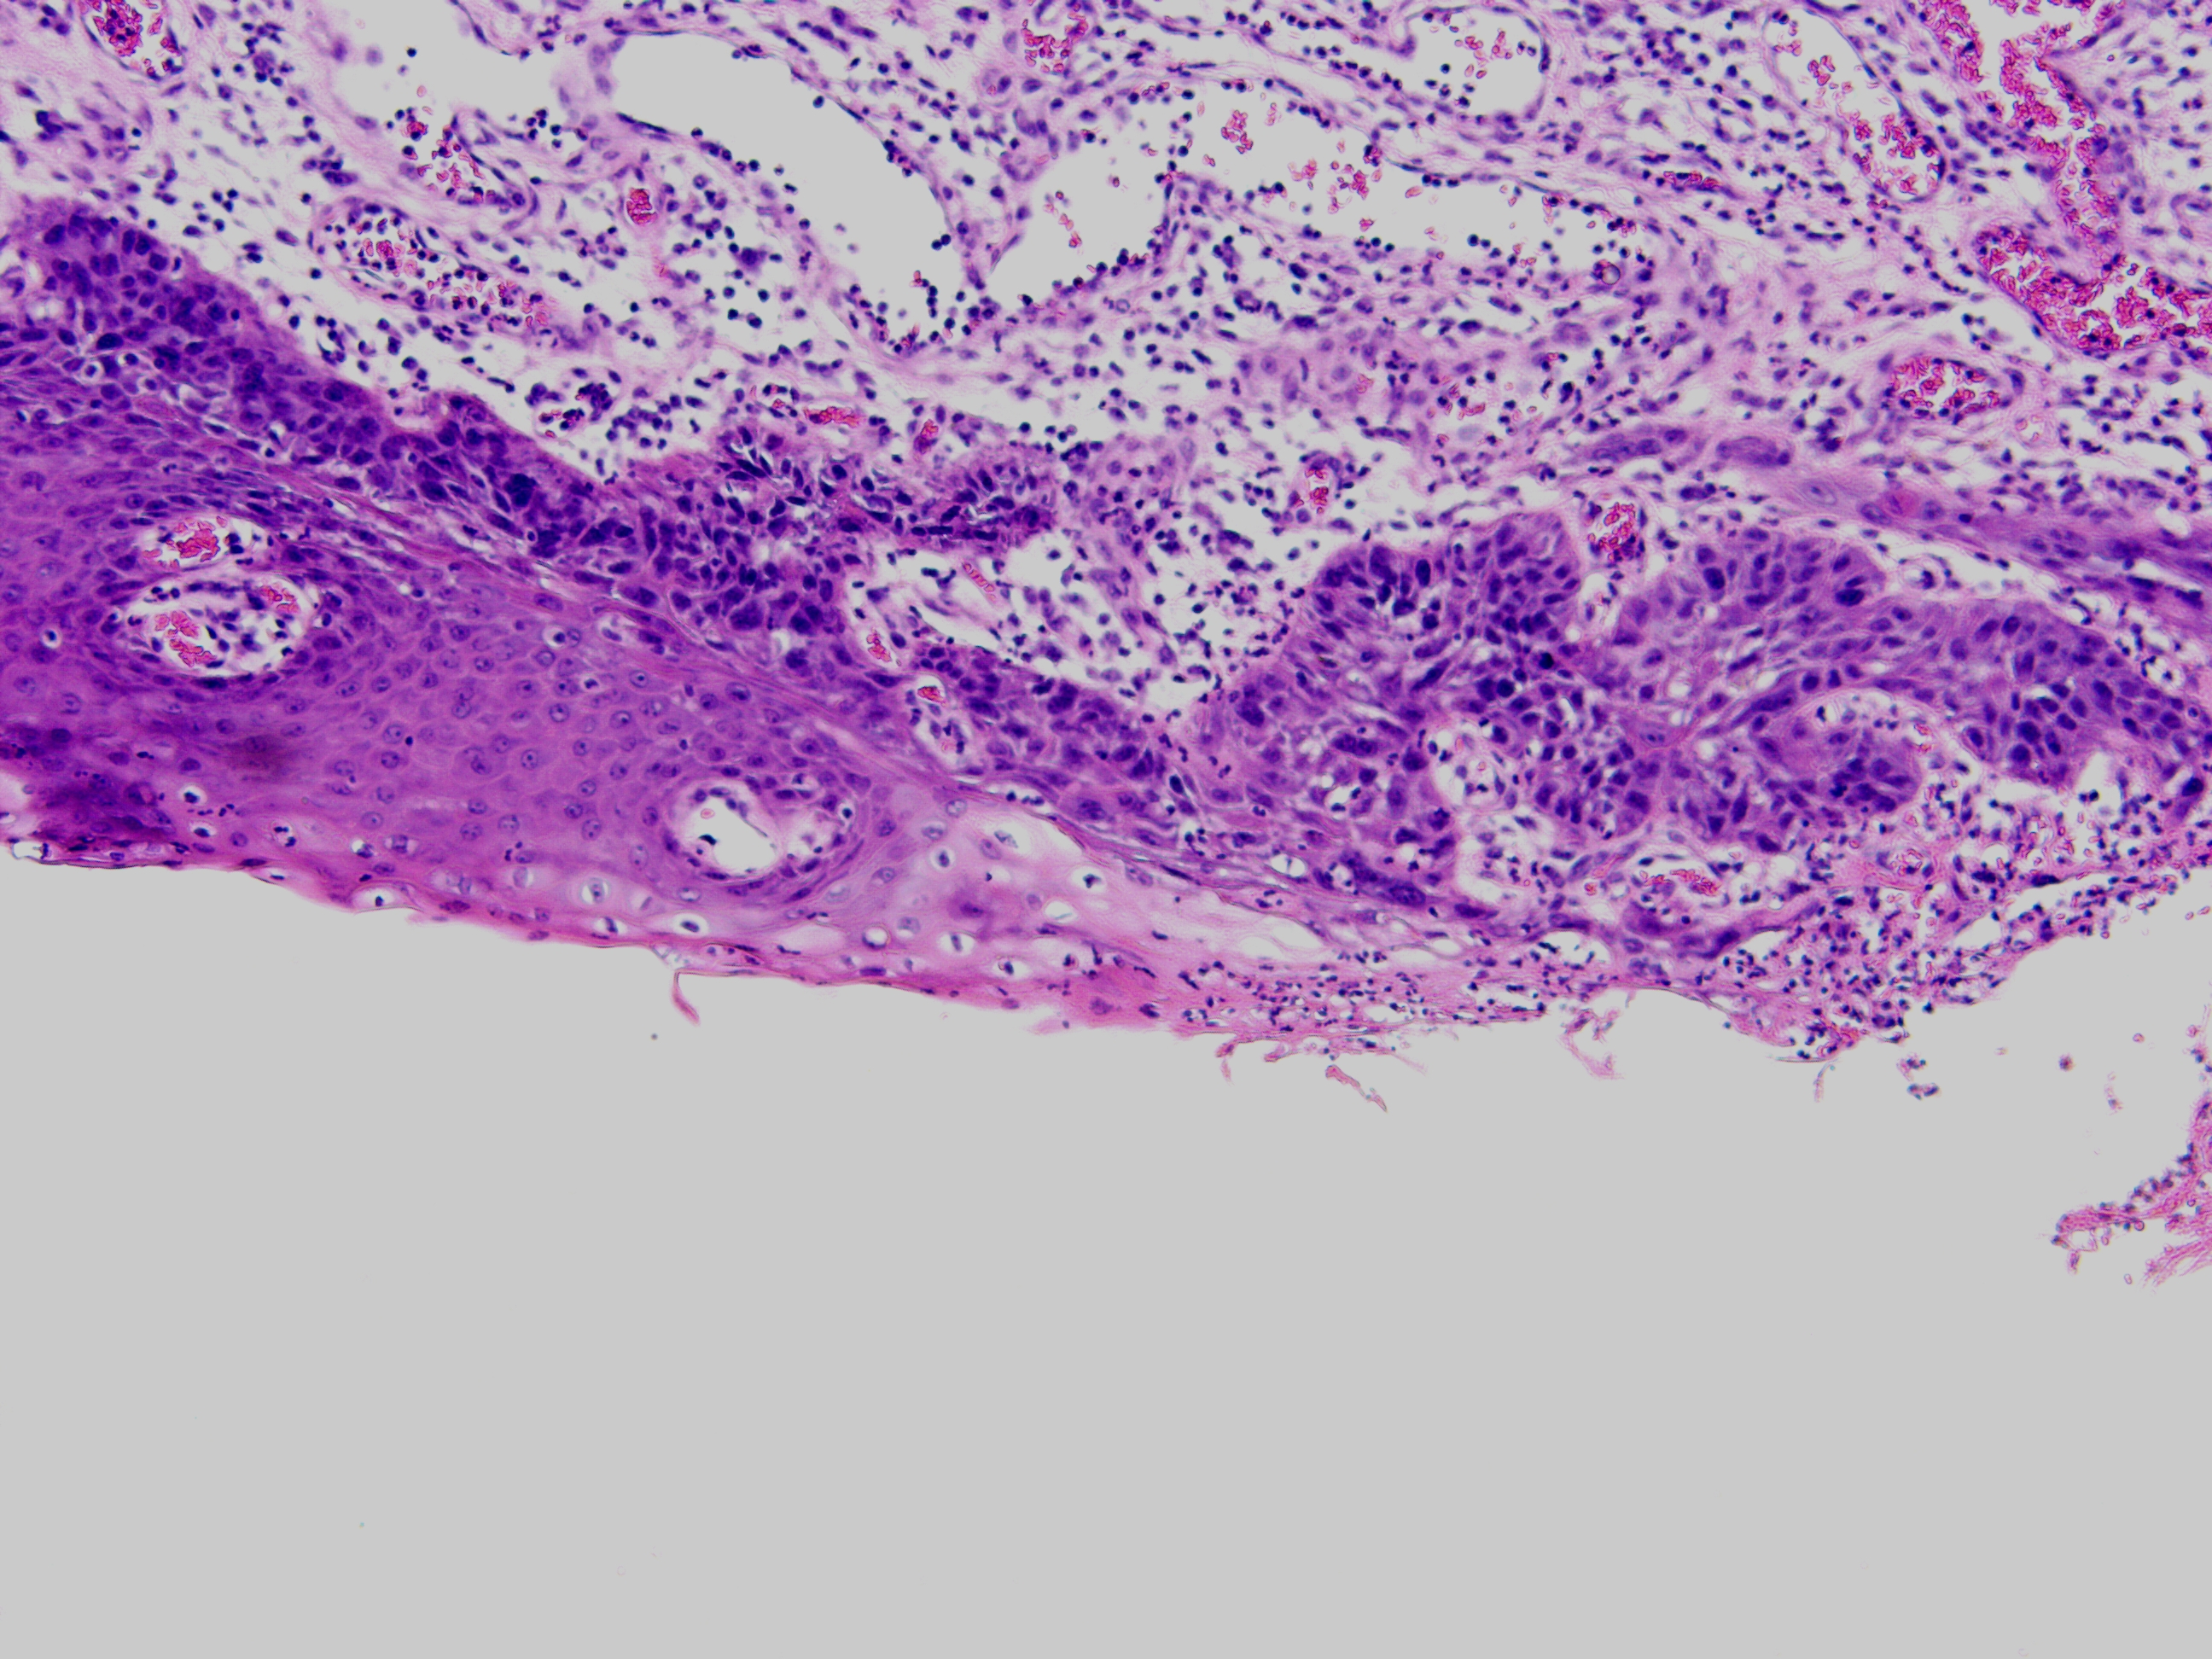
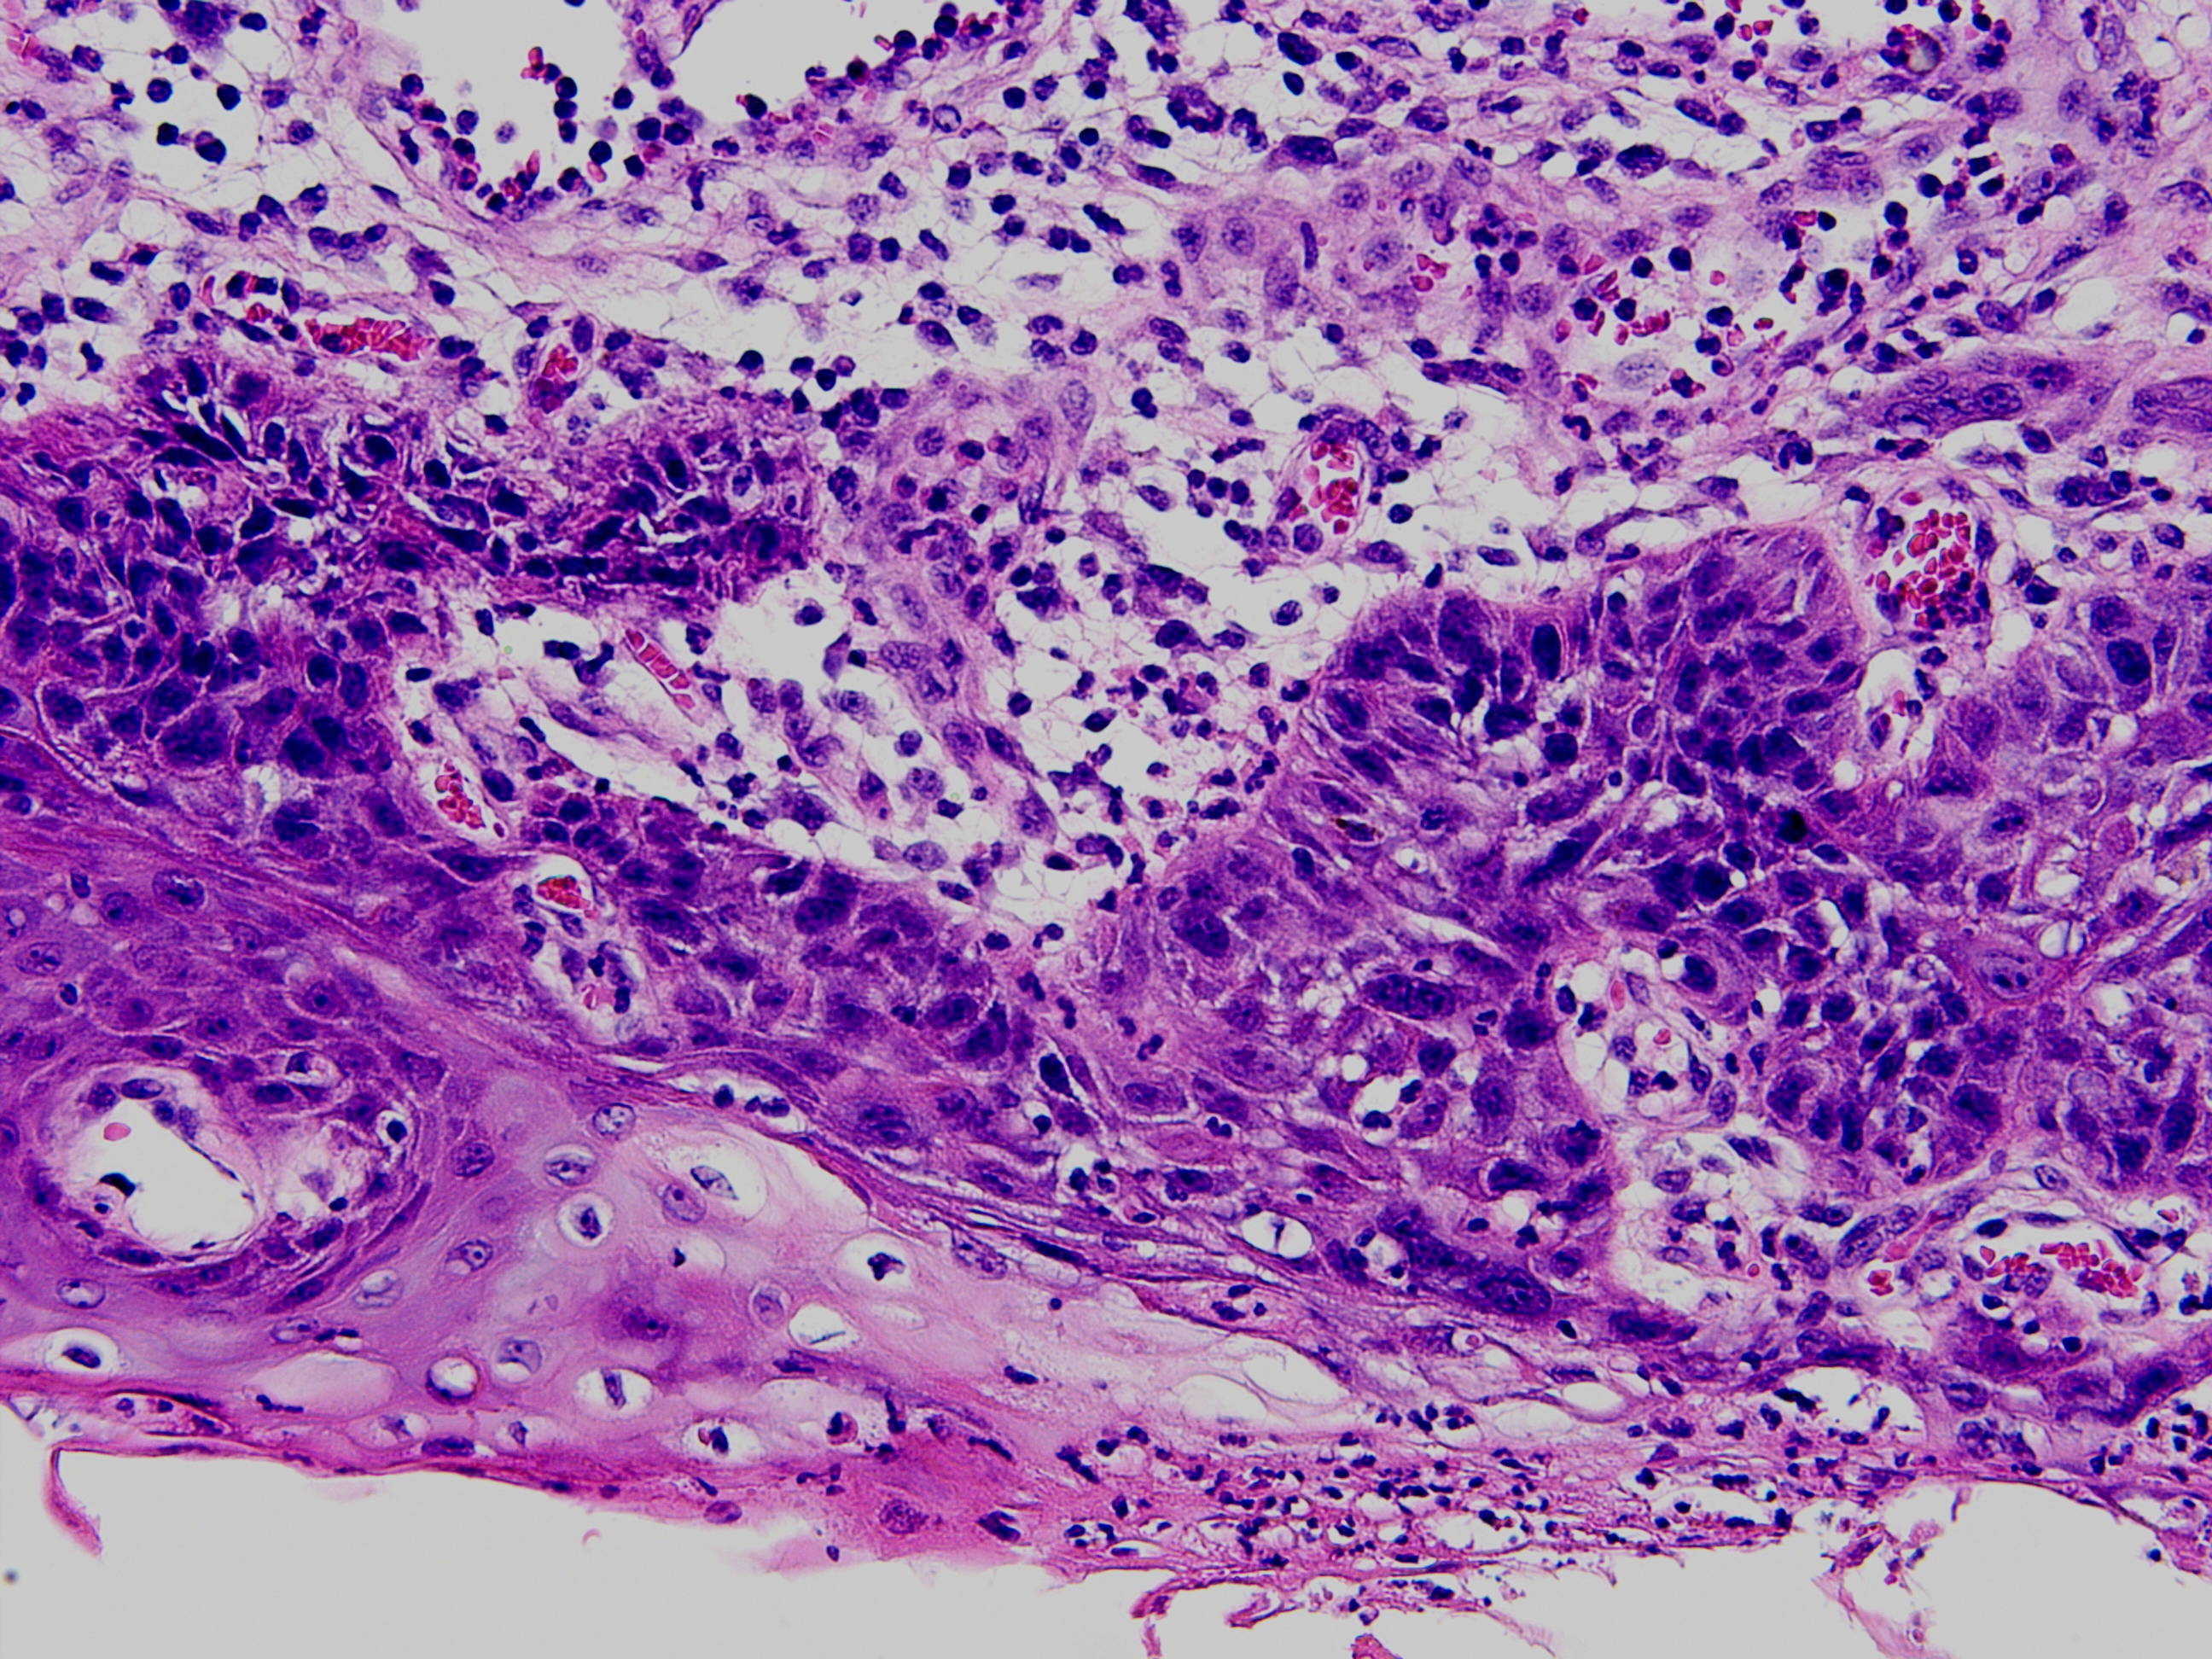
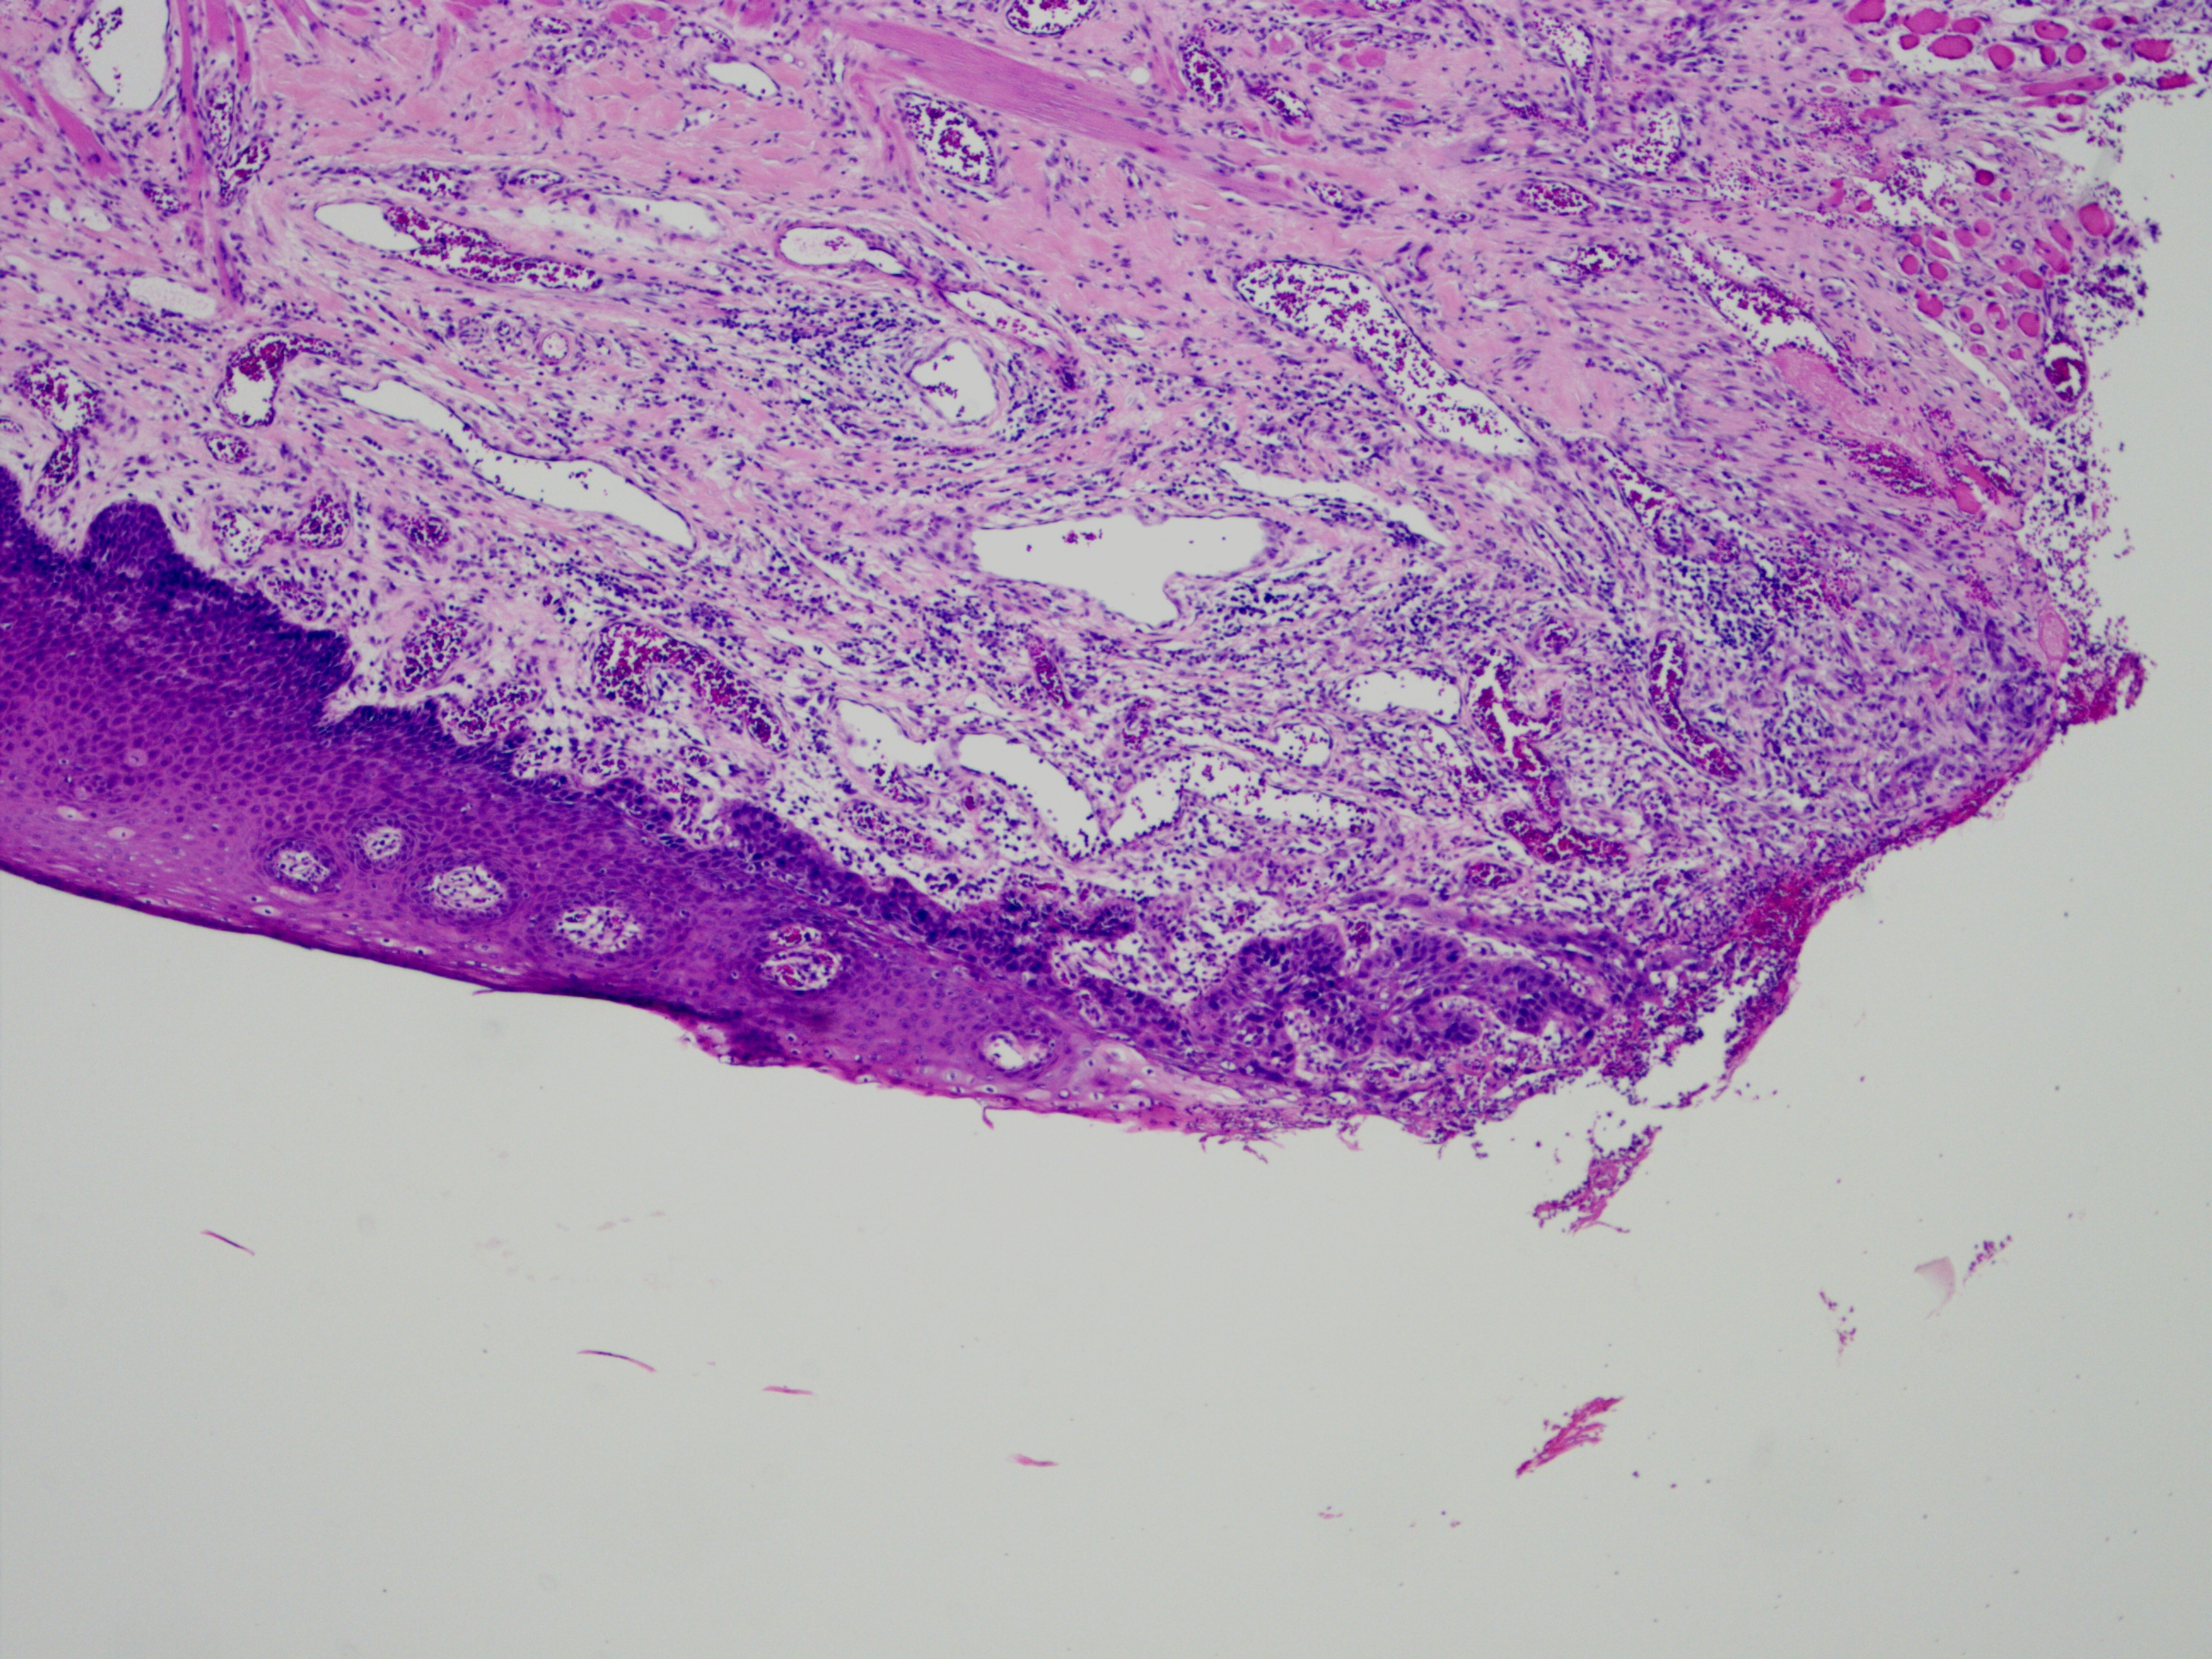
Formalin-fixed, paraffin-embedded tissue from the tongue, stained with H&E; three microscope photos from the tumor at ×100, ×200 and ×40, in that order.
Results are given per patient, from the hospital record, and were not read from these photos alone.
{"diagnosis": "squamous cell carcinoma", "differentiation": "well differentiated", "recorded_in_chart": {"vascular_invasion": false, "perineural_invasion": false, "lymph_node_metastasis": false, "surgical_margin": "clear of tumor"}}